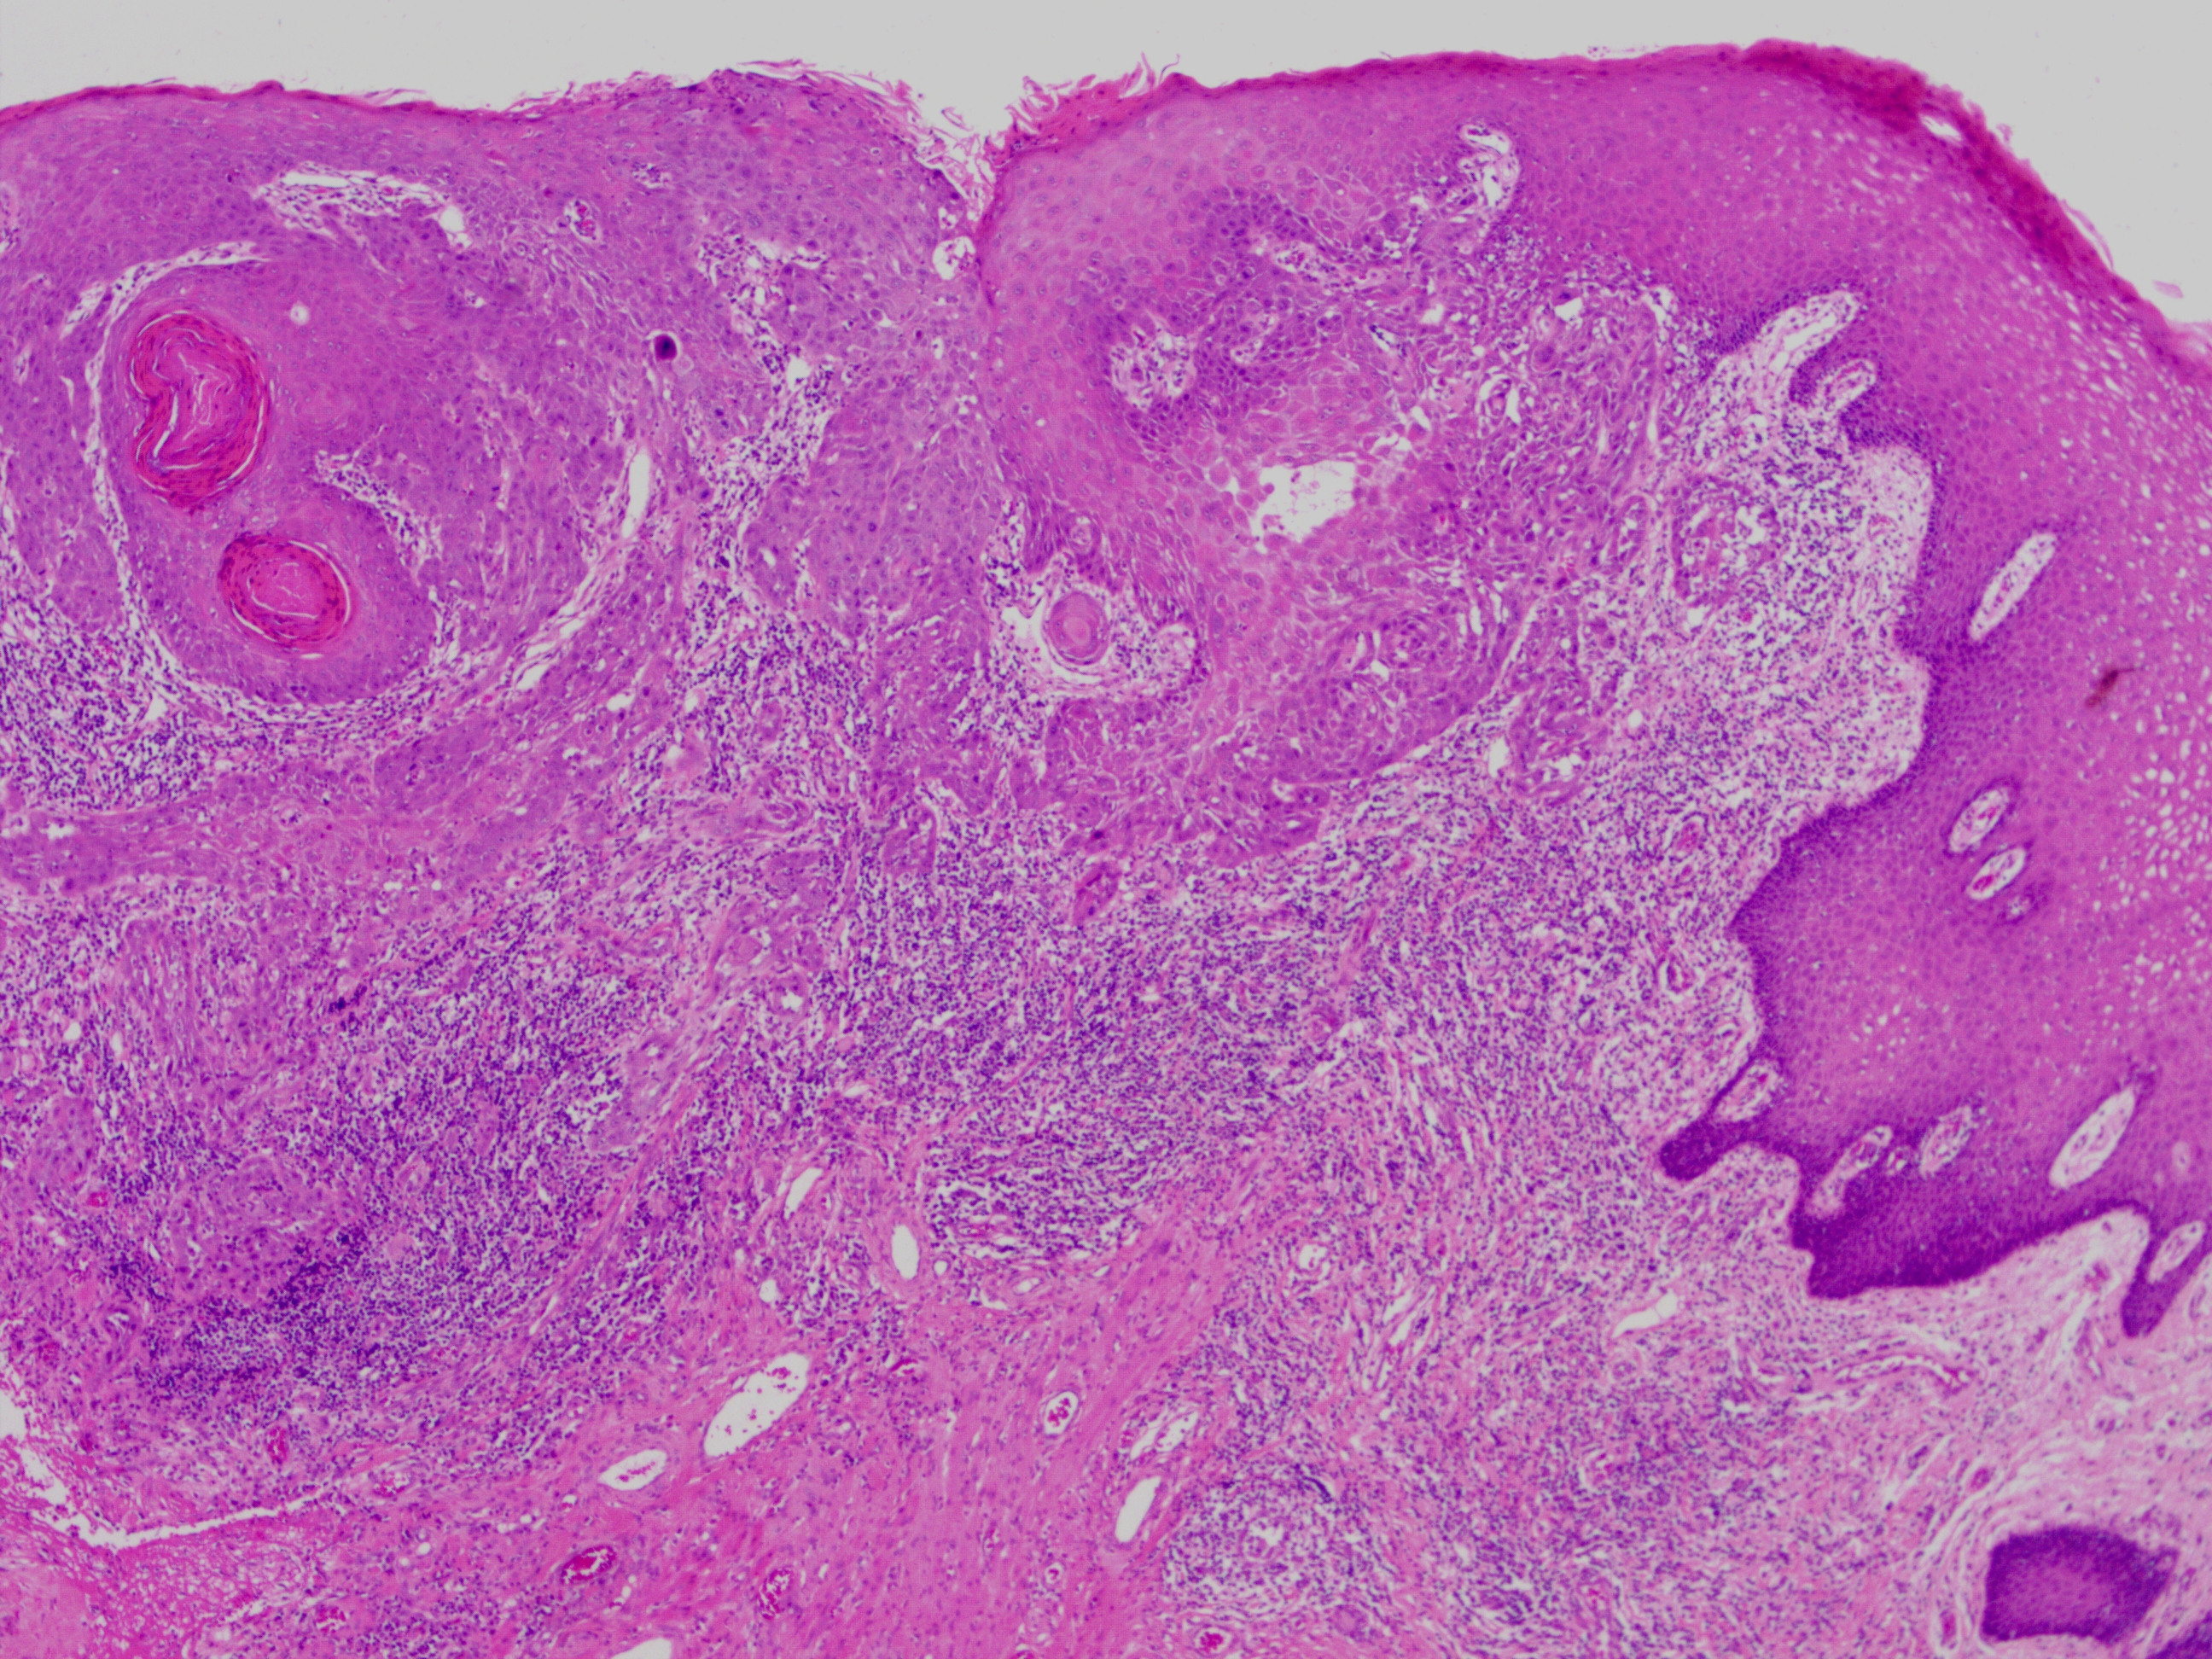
(H&E, 4x objective)
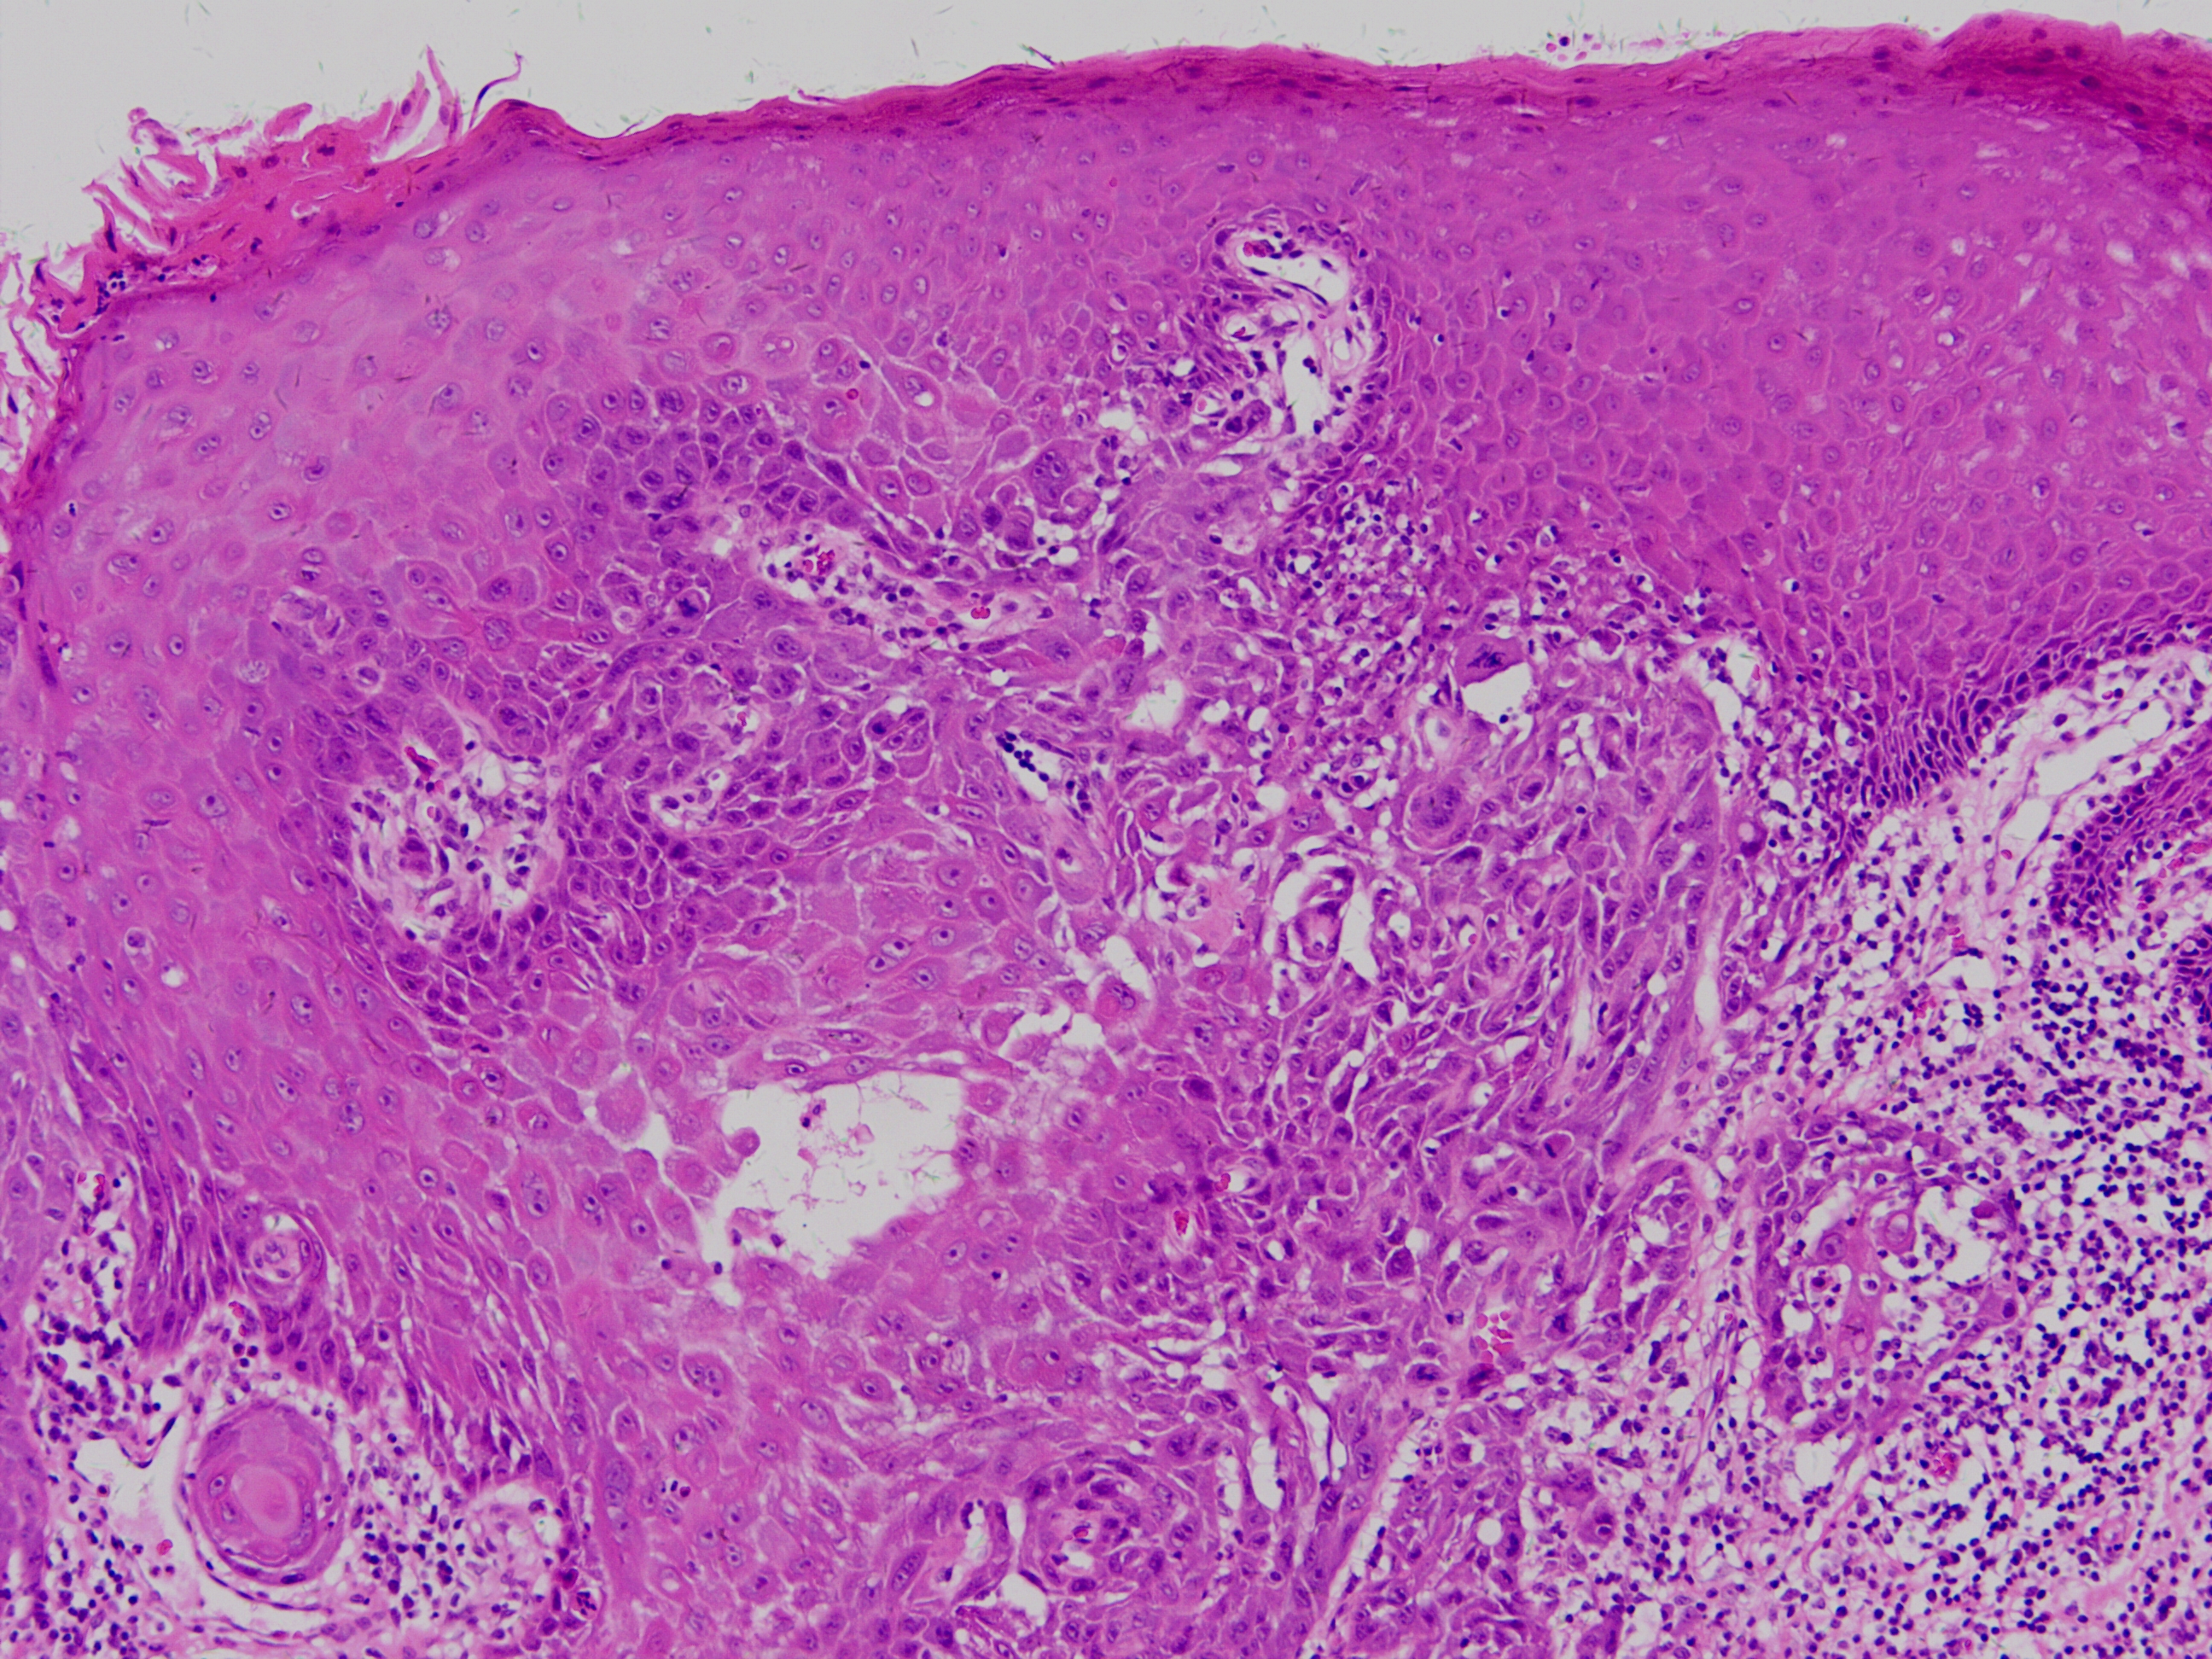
(H&E, 10x objective)
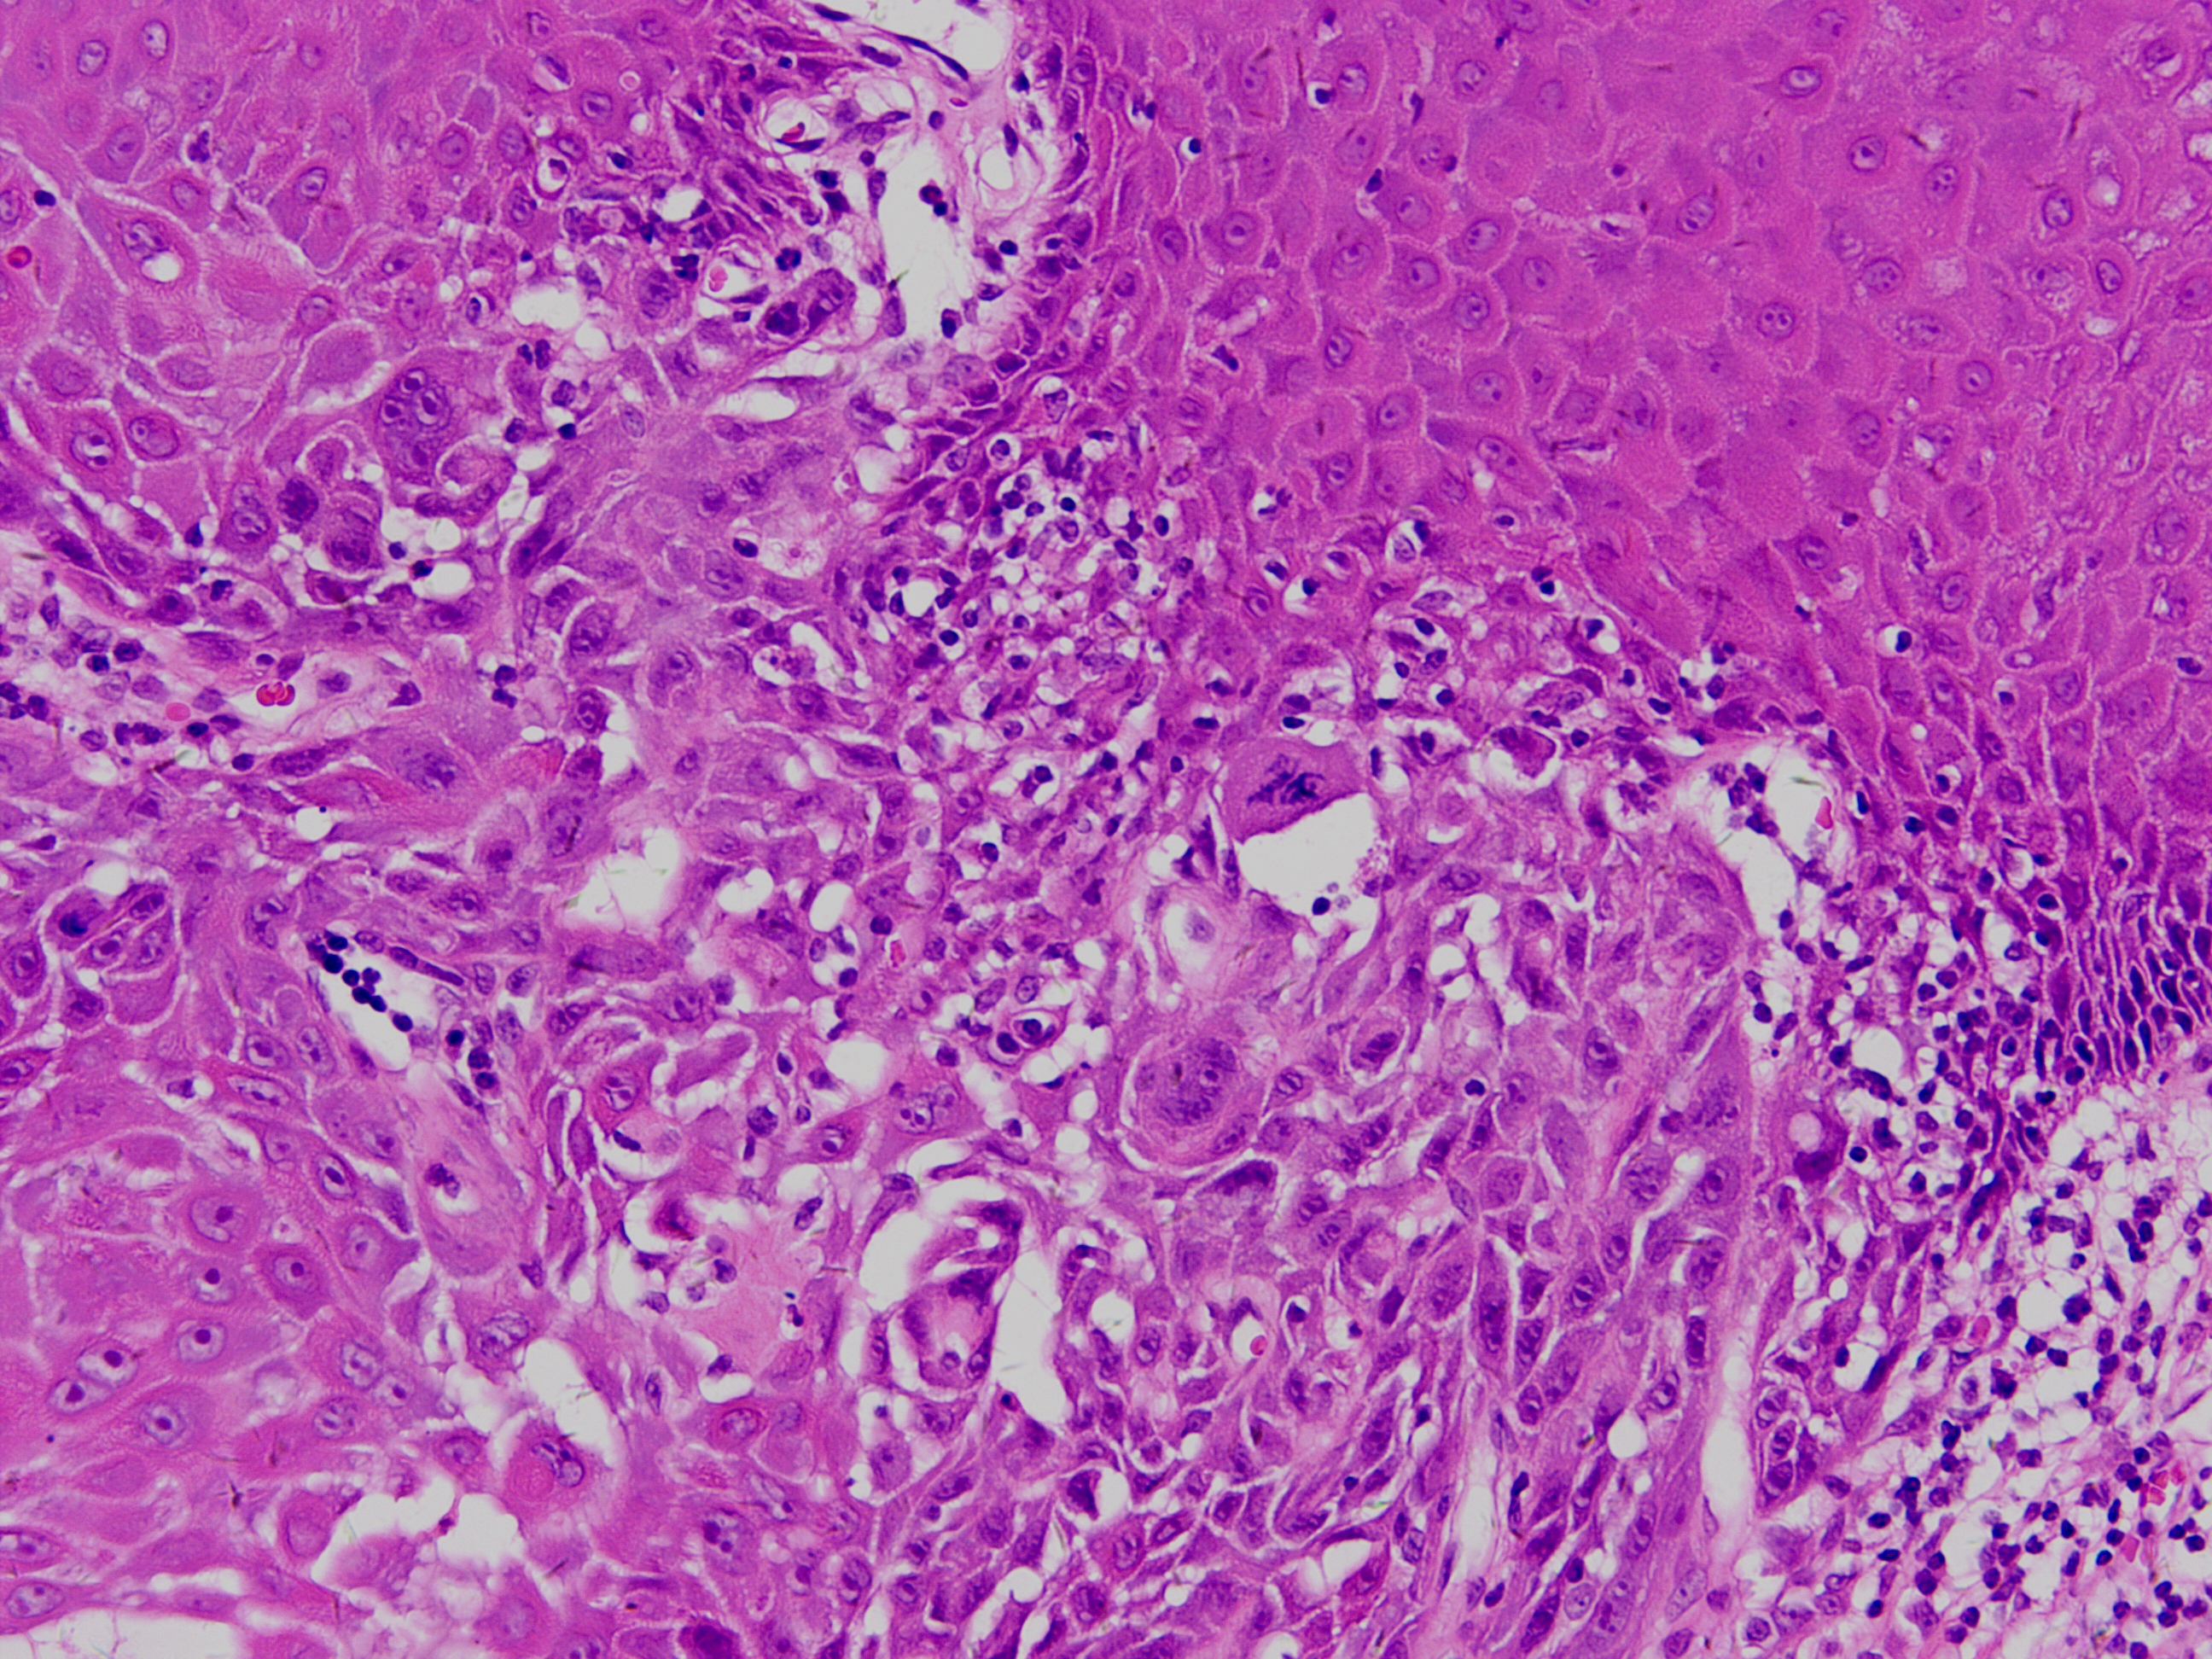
(H&E, 20x objective)
Three views of one area: a lesion removed from the tongue, stained with H&E, showing the tumor.
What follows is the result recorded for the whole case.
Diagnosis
Moderately differentiated squamous cell carcinoma of the tongue.